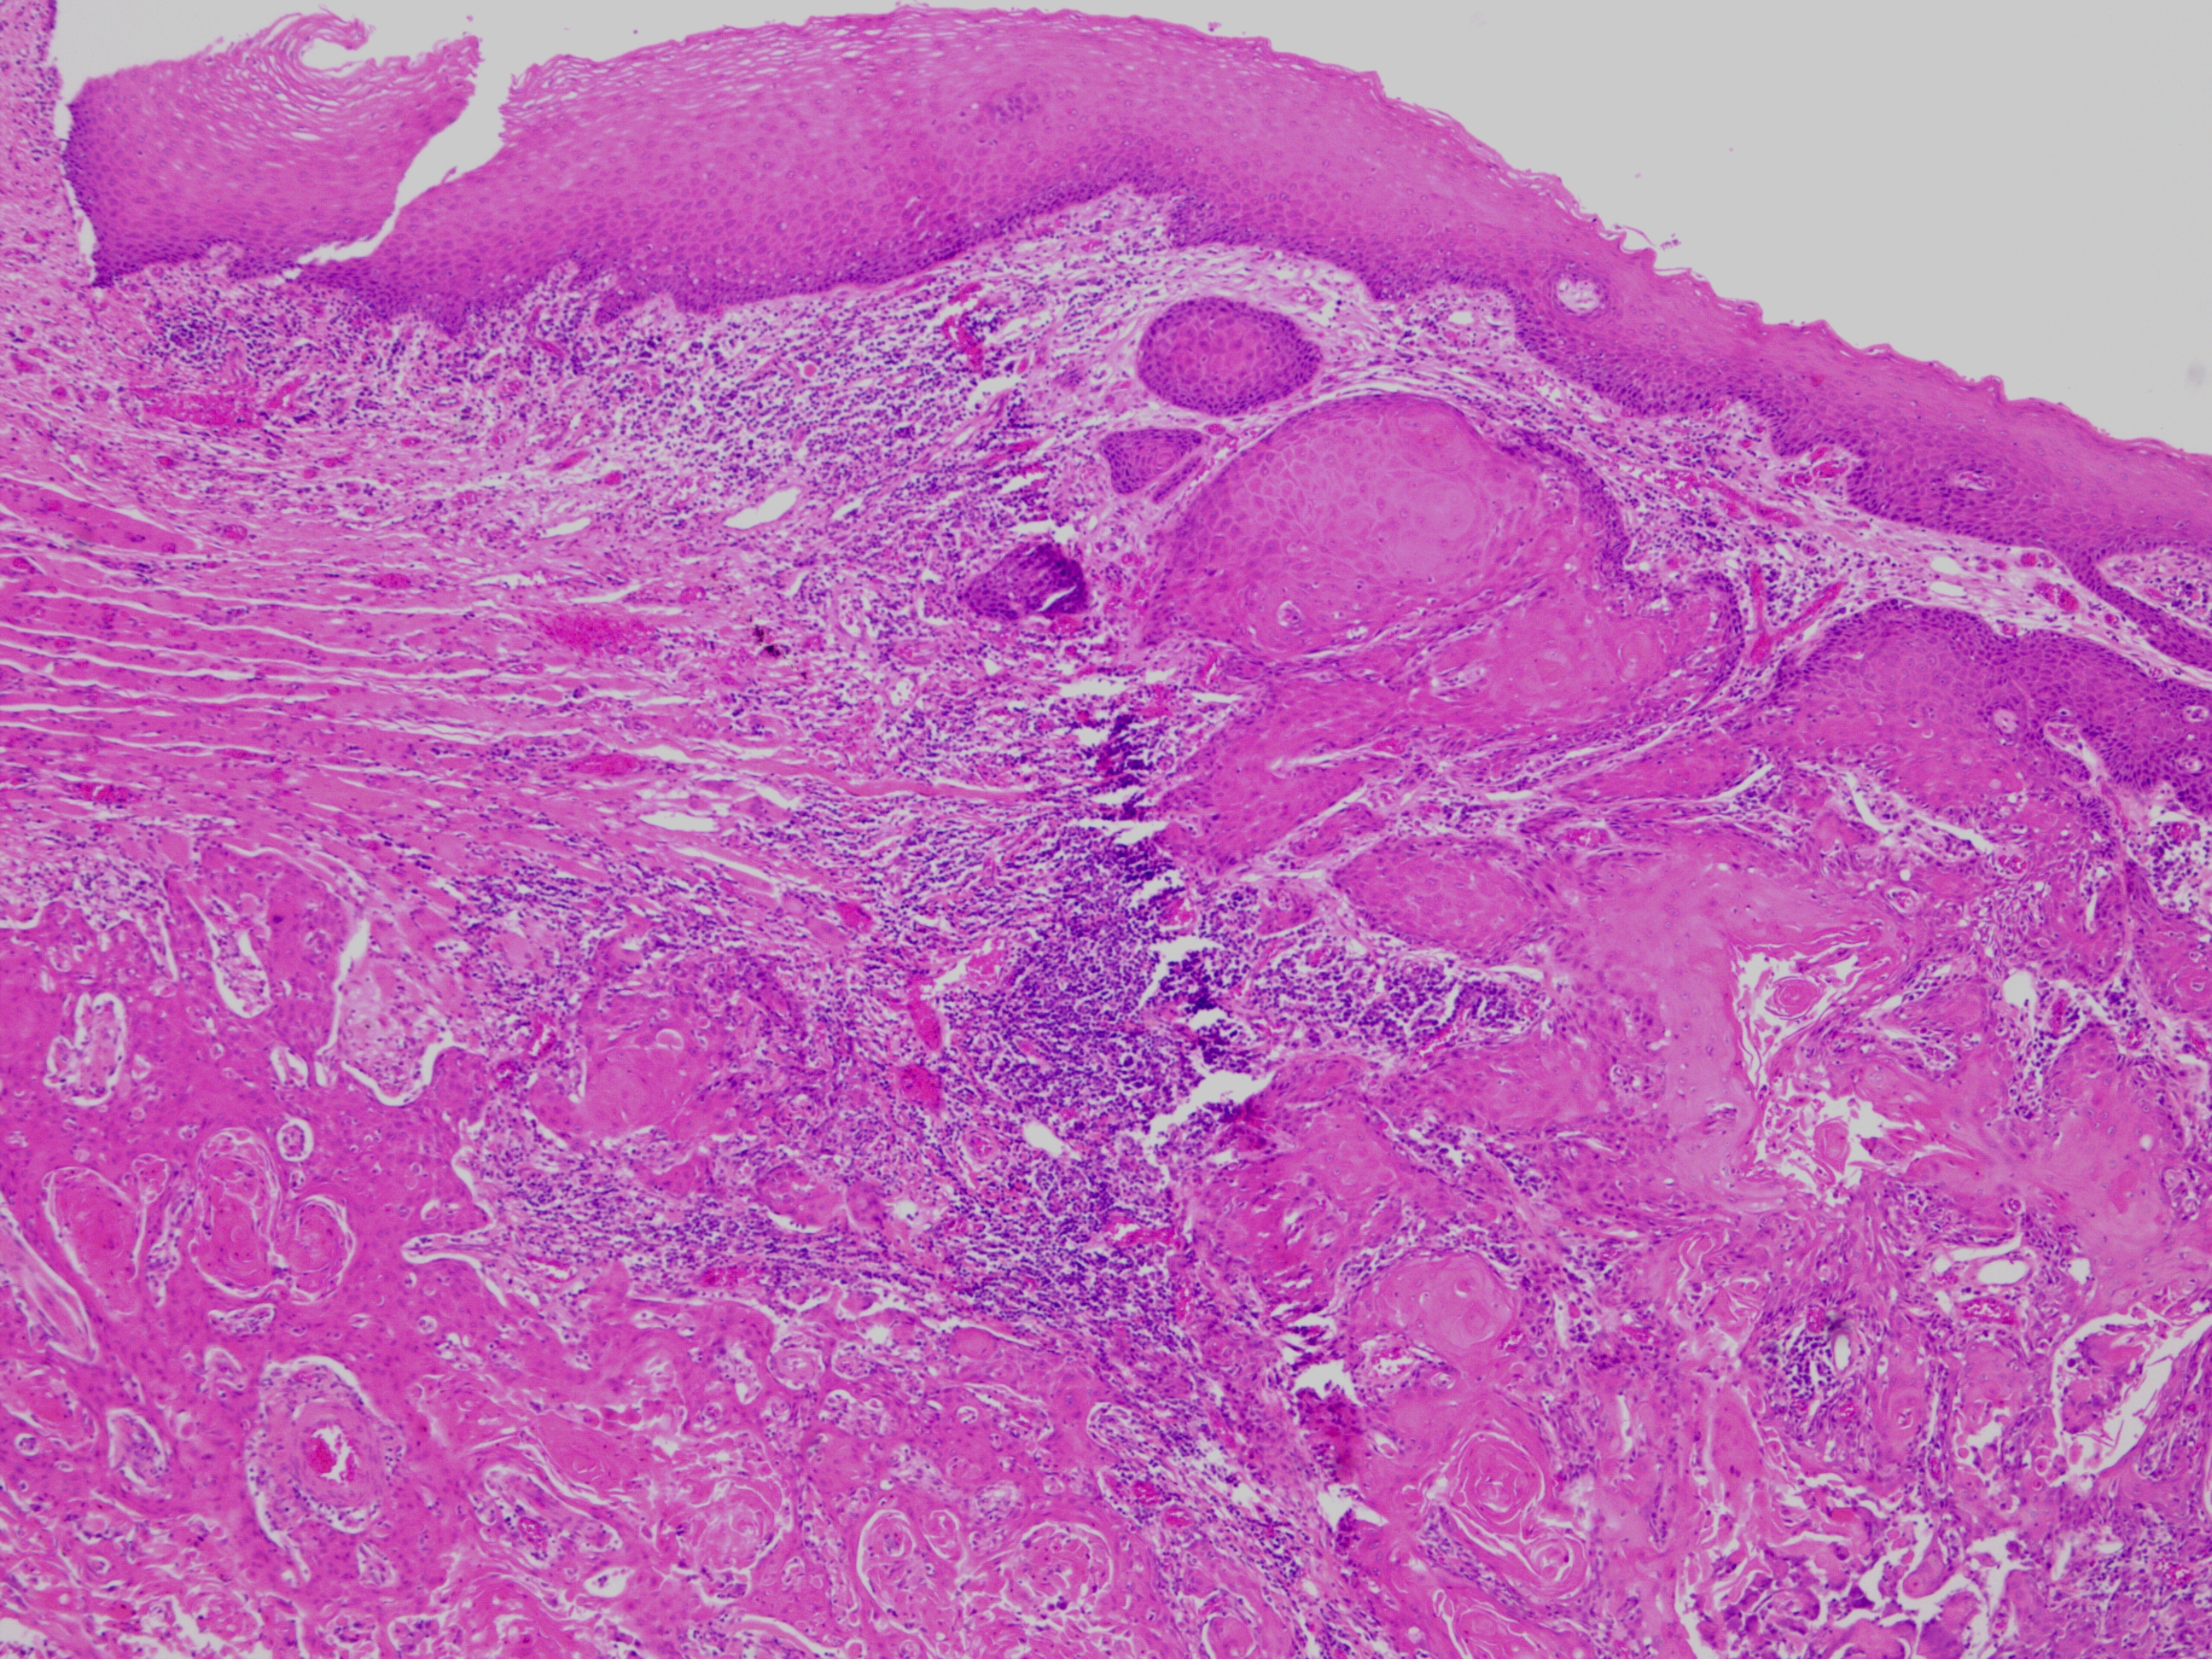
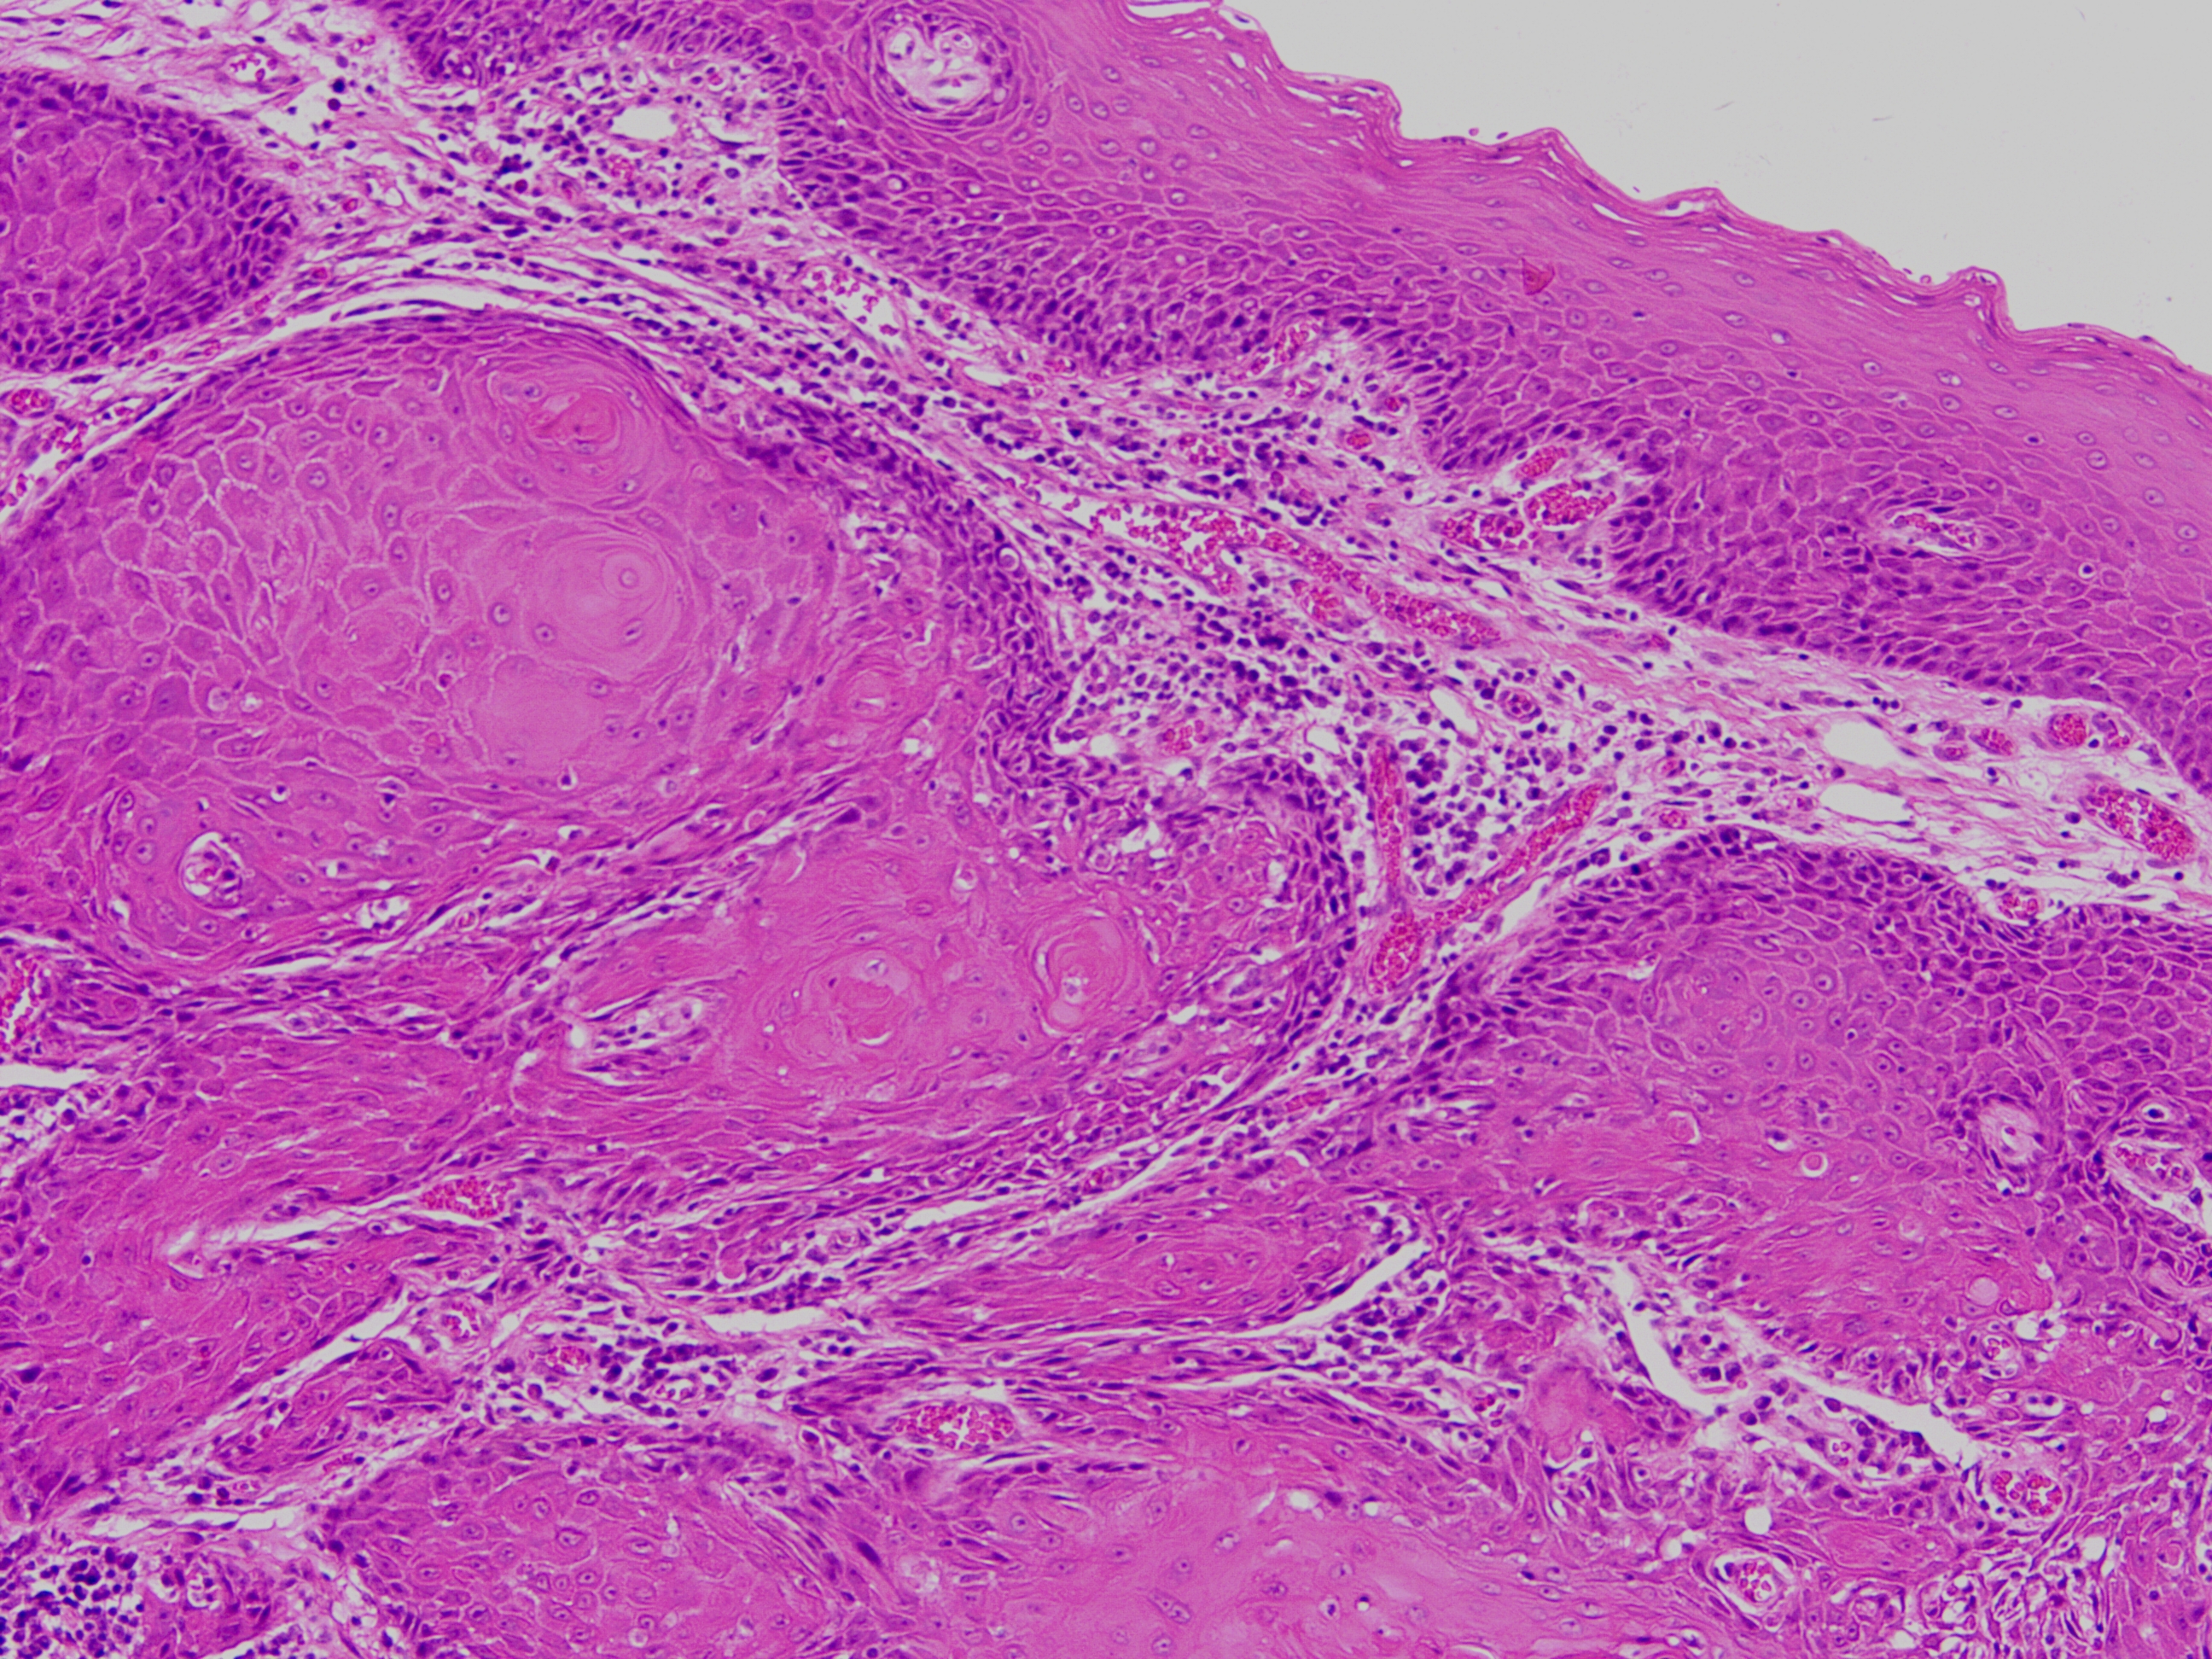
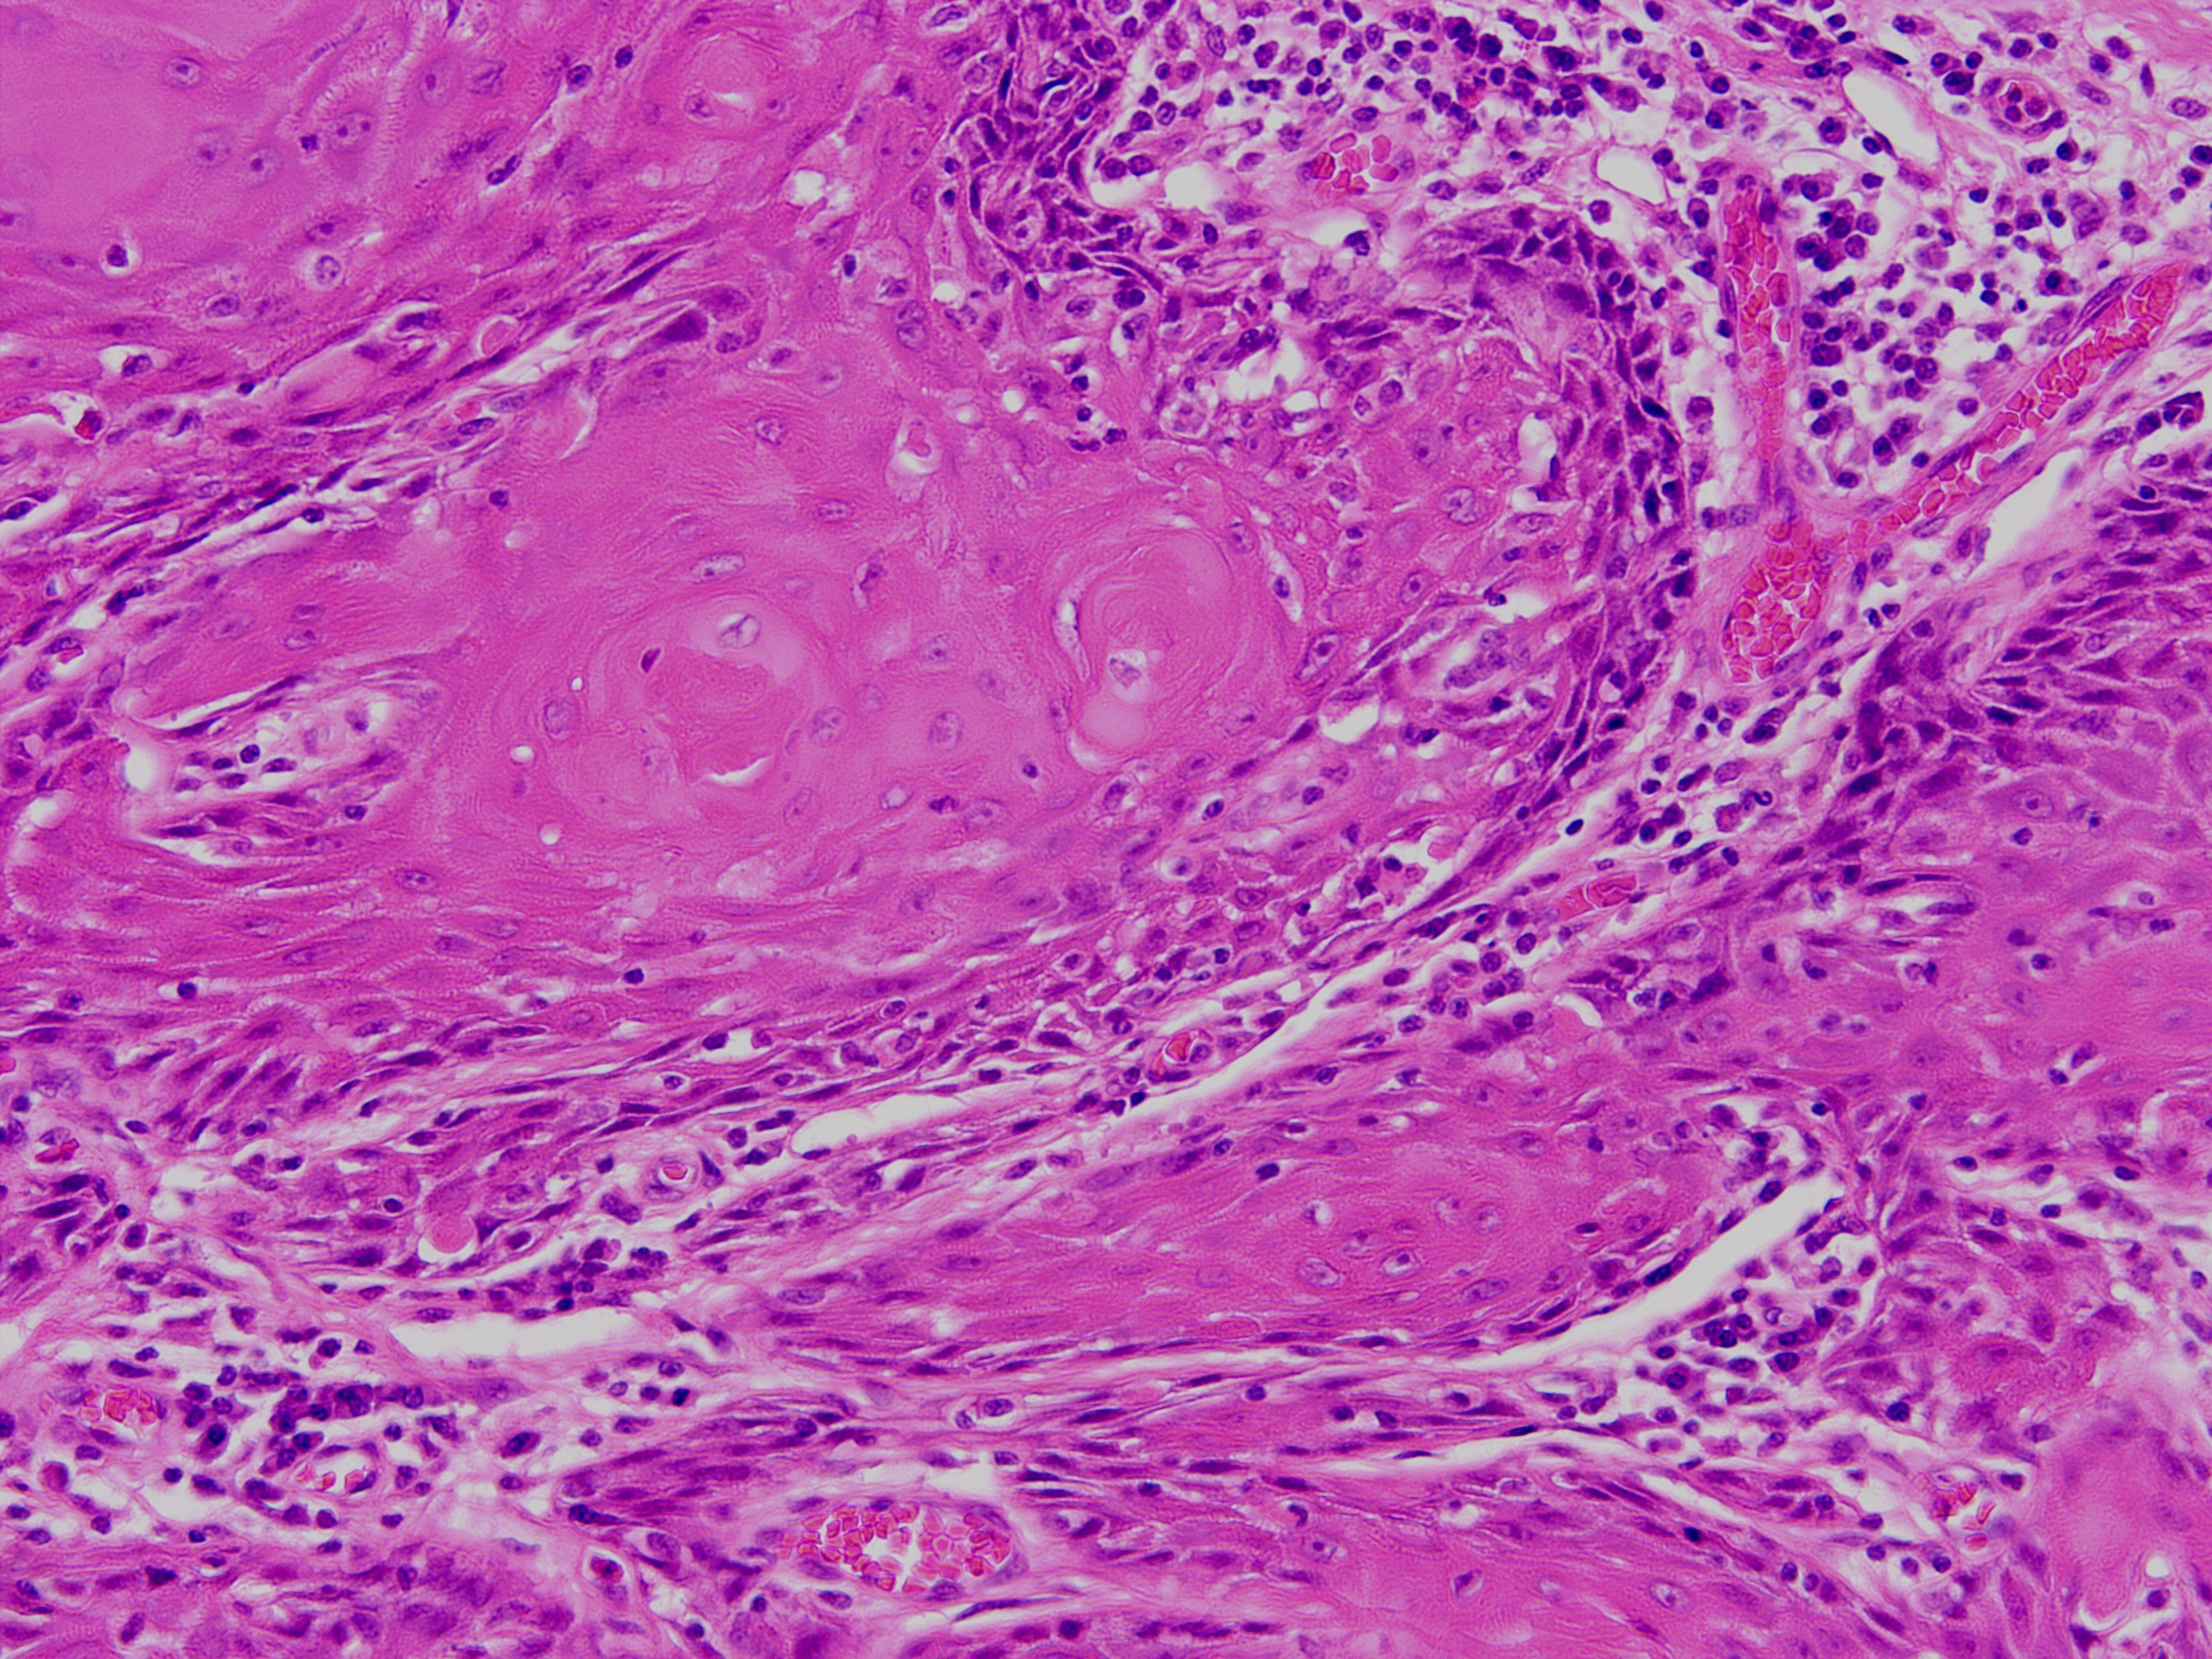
Light microscopy, hematoxylin and eosin stain, tissue from the gingiva or jaw. In view is the lesion at original magnifications of x40, x100 and x200, in that order.
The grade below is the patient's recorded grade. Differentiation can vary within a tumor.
Pathology gave a diagnosis of well differentiated squamous cell carcinoma of the gingiva or jaw.